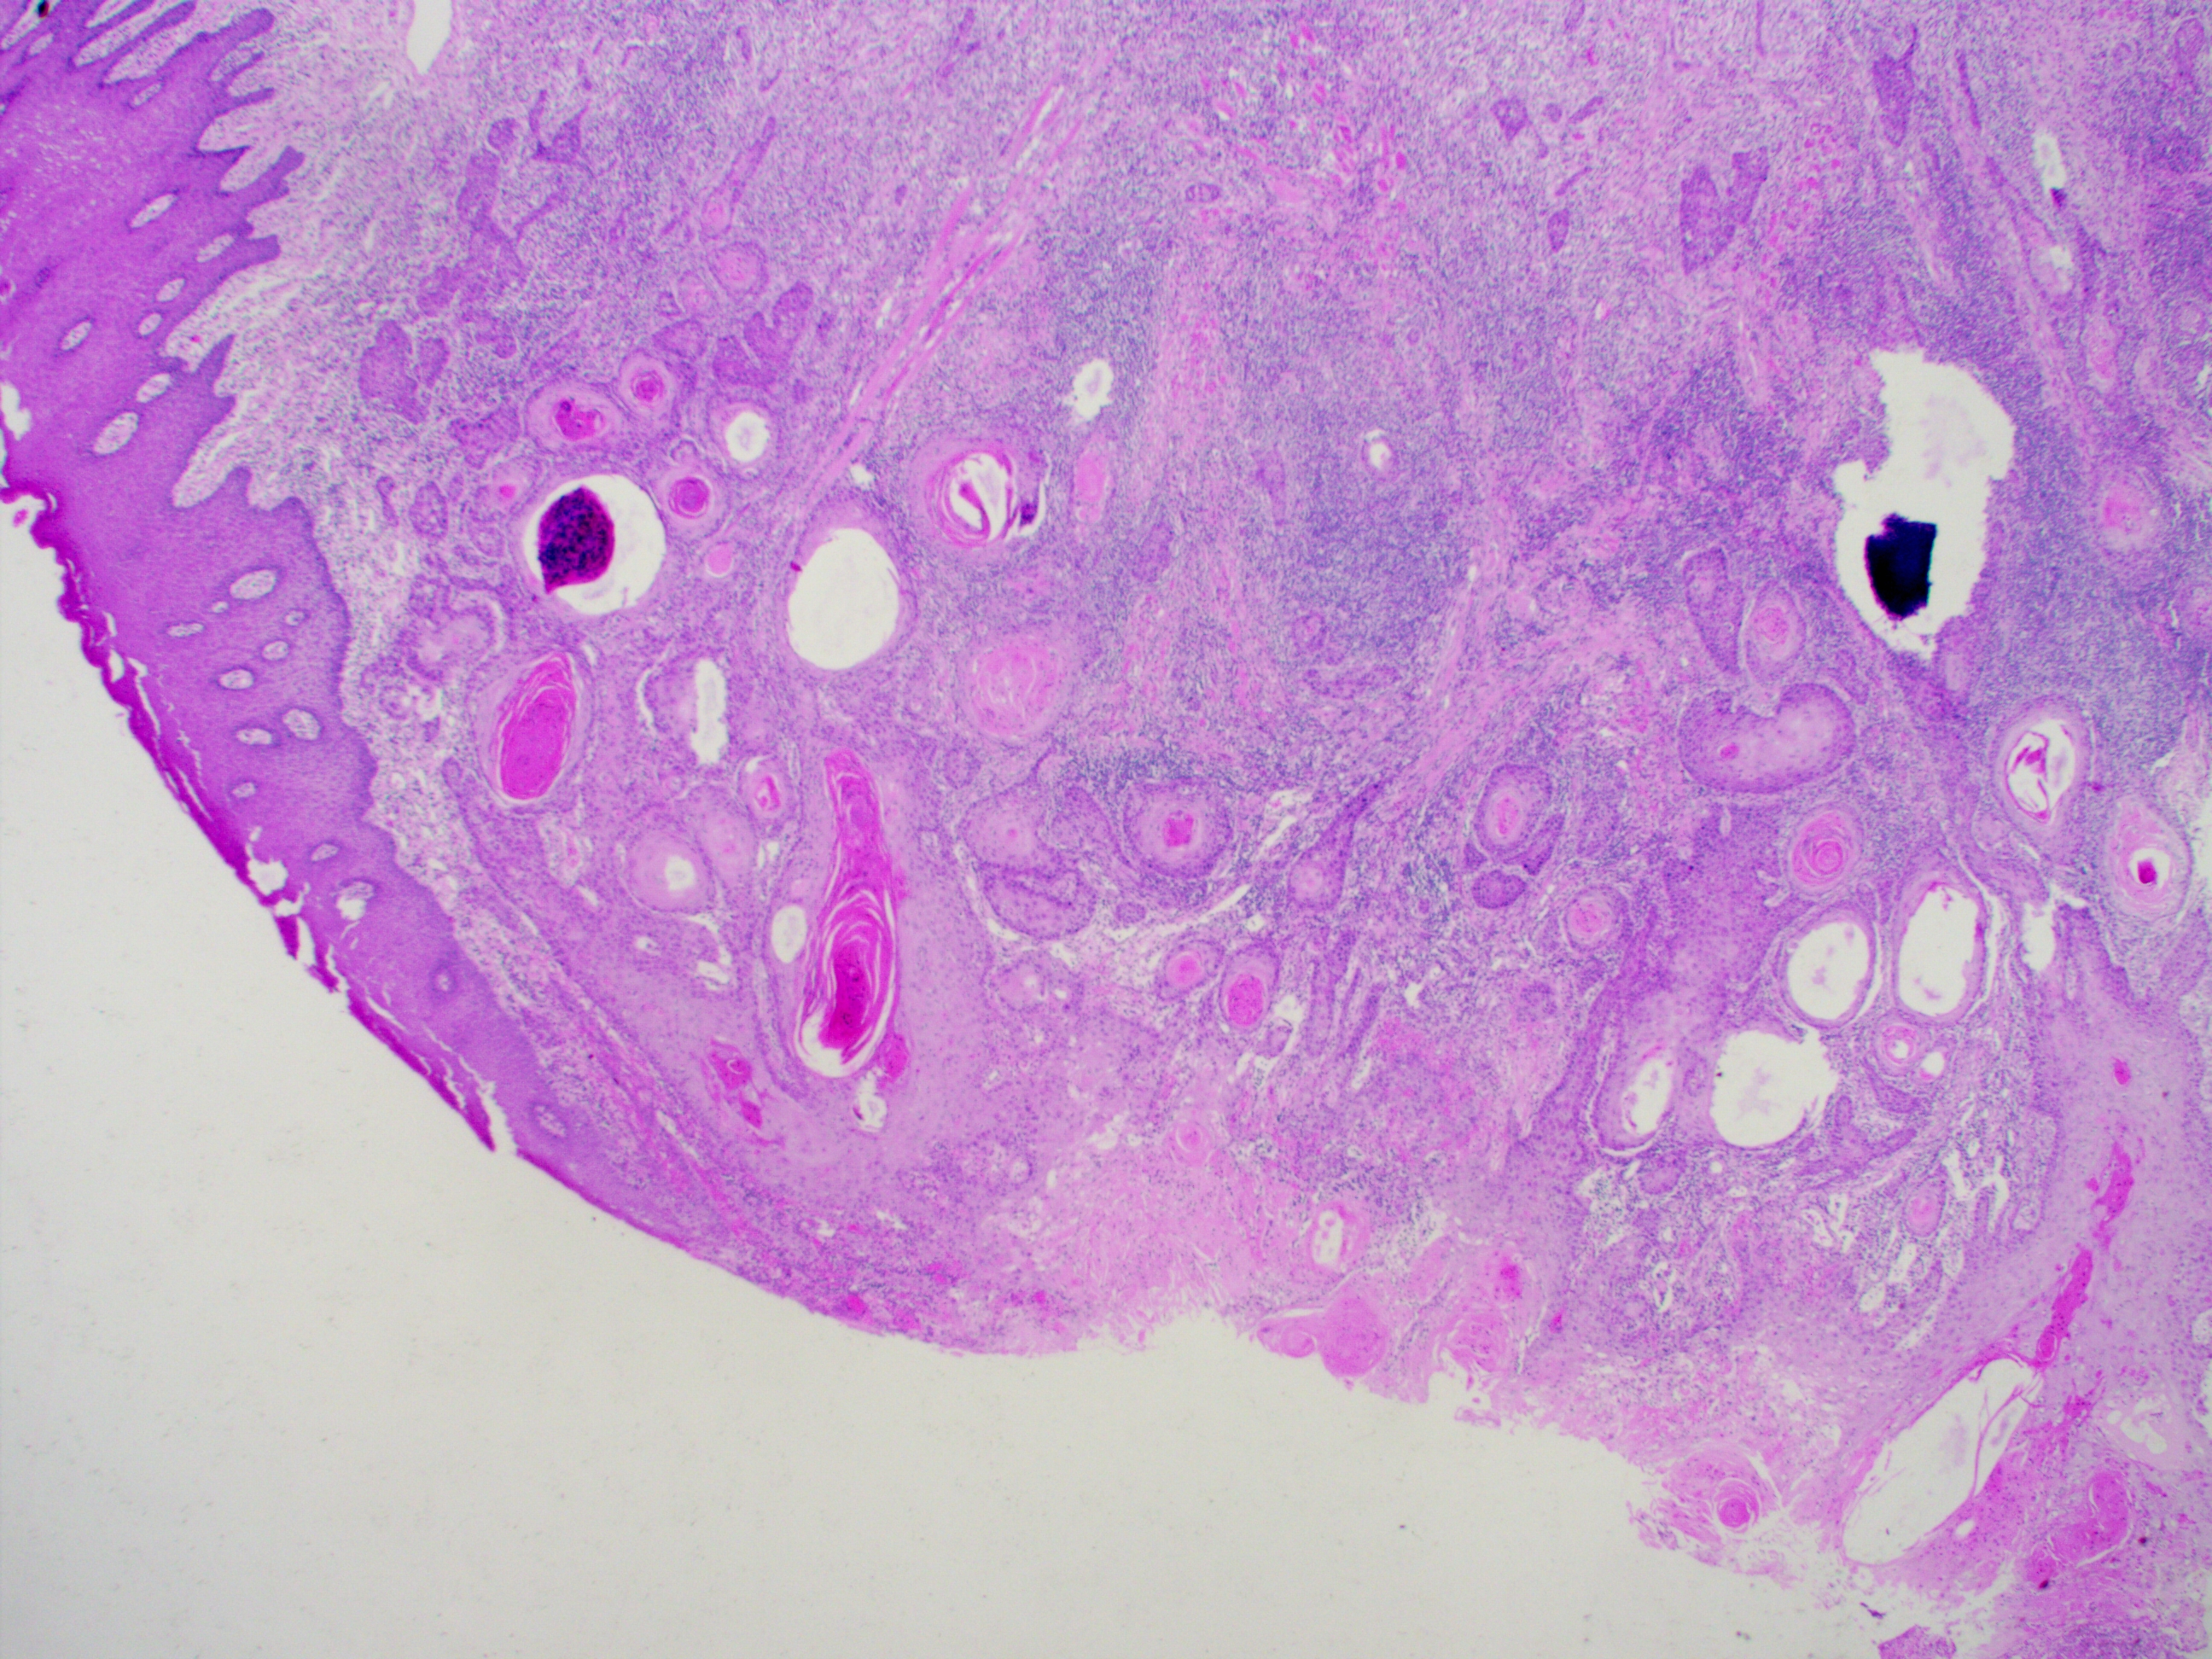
Above: 2x objective.
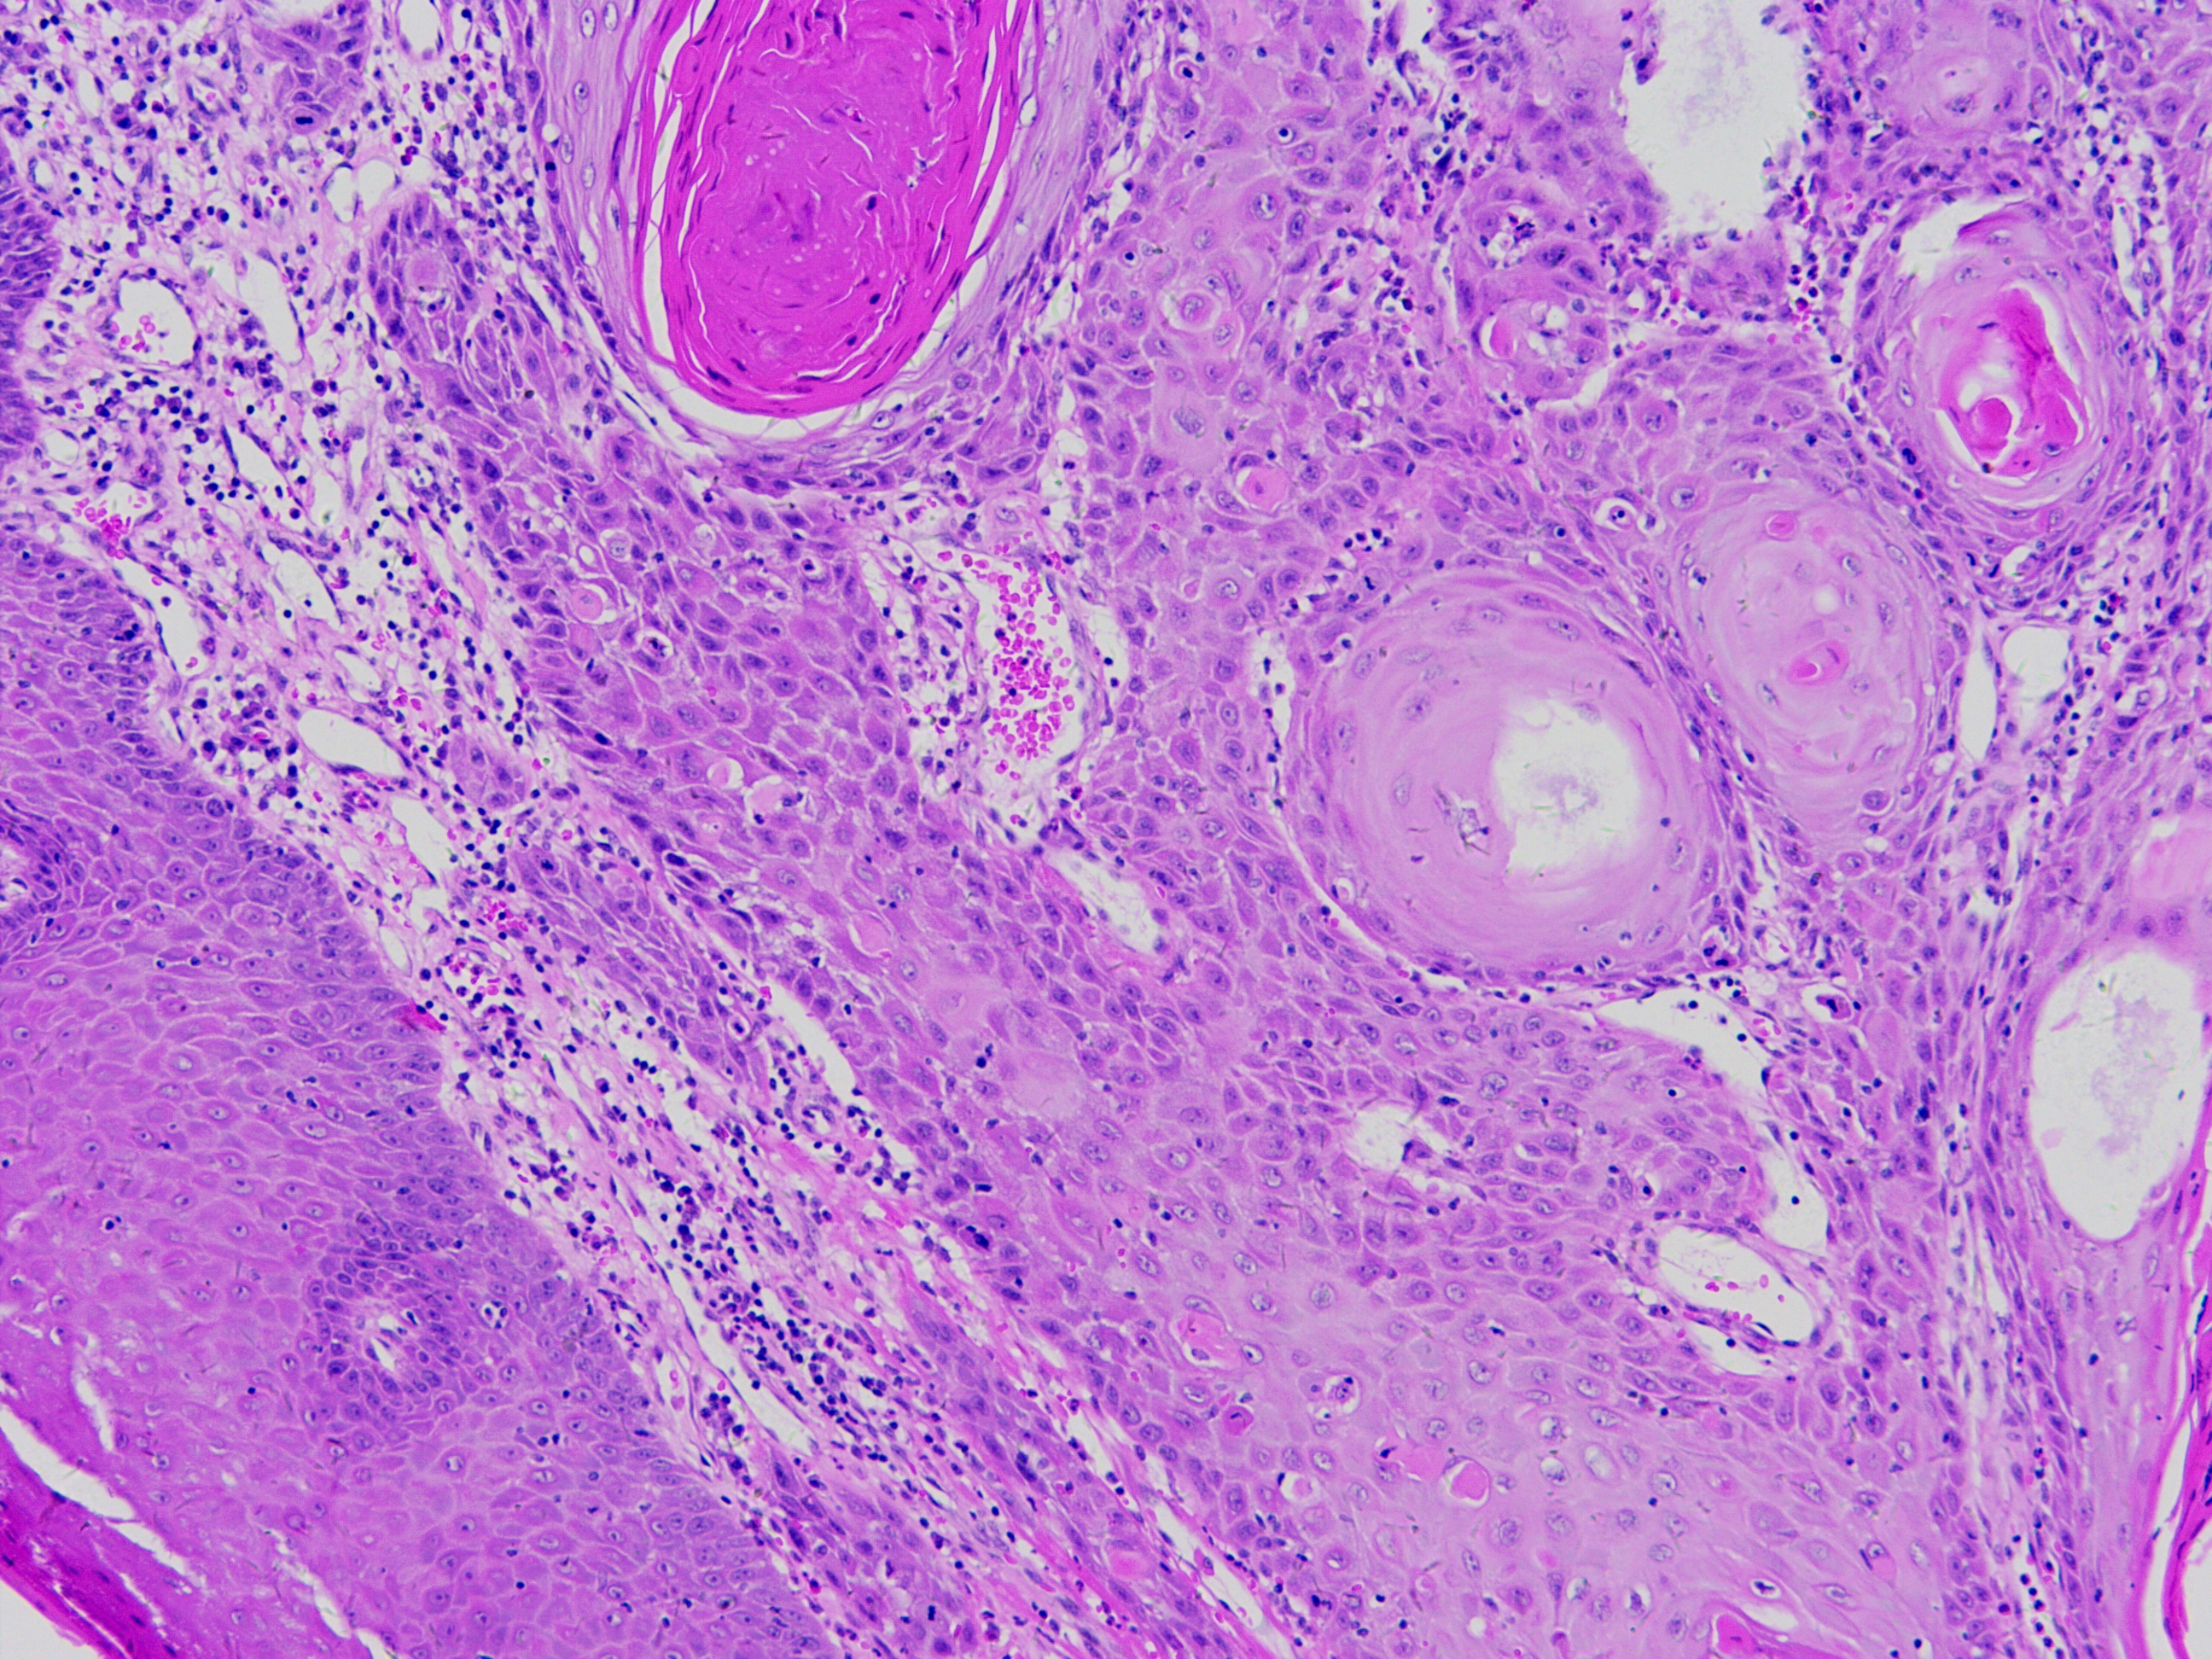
Above: 10x objective.
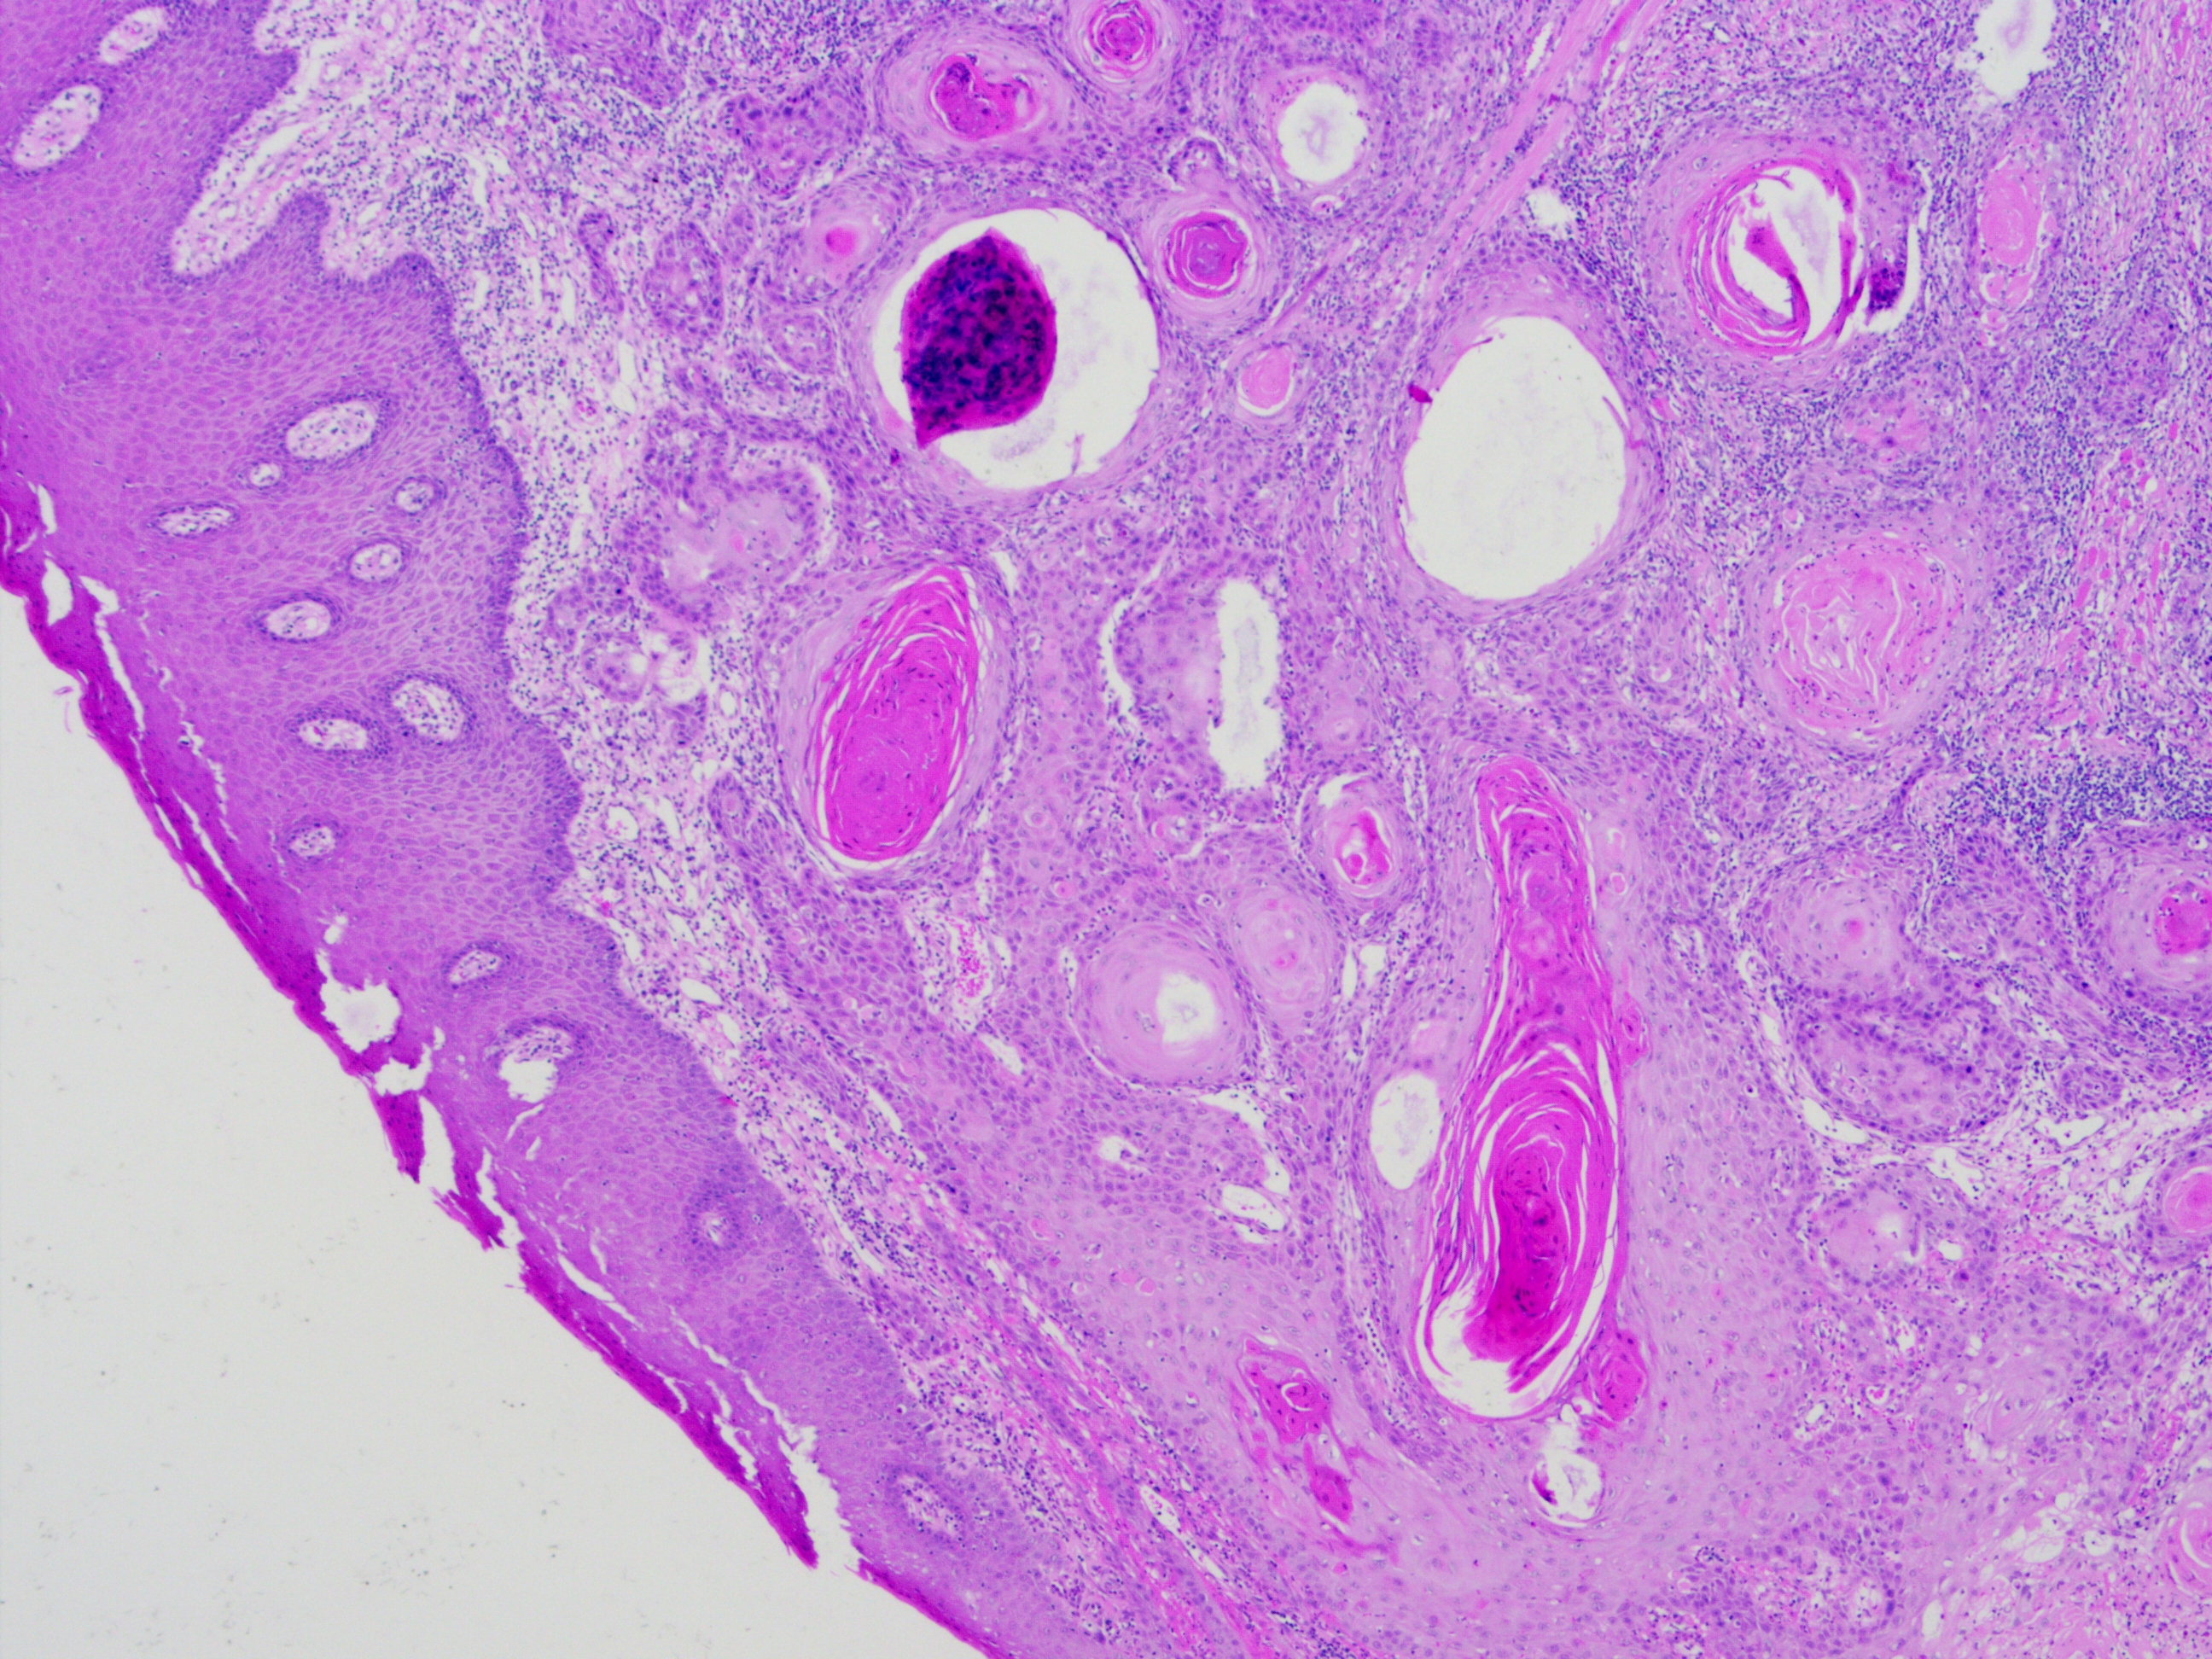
Above: 4x objective.
H&E-stained tissue from a patient who had surgery for a lesion of the tongue. The photos show the lesion.
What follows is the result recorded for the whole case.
Pathology gave a diagnosis of moderately differentiated oral squamous cell carcinoma.